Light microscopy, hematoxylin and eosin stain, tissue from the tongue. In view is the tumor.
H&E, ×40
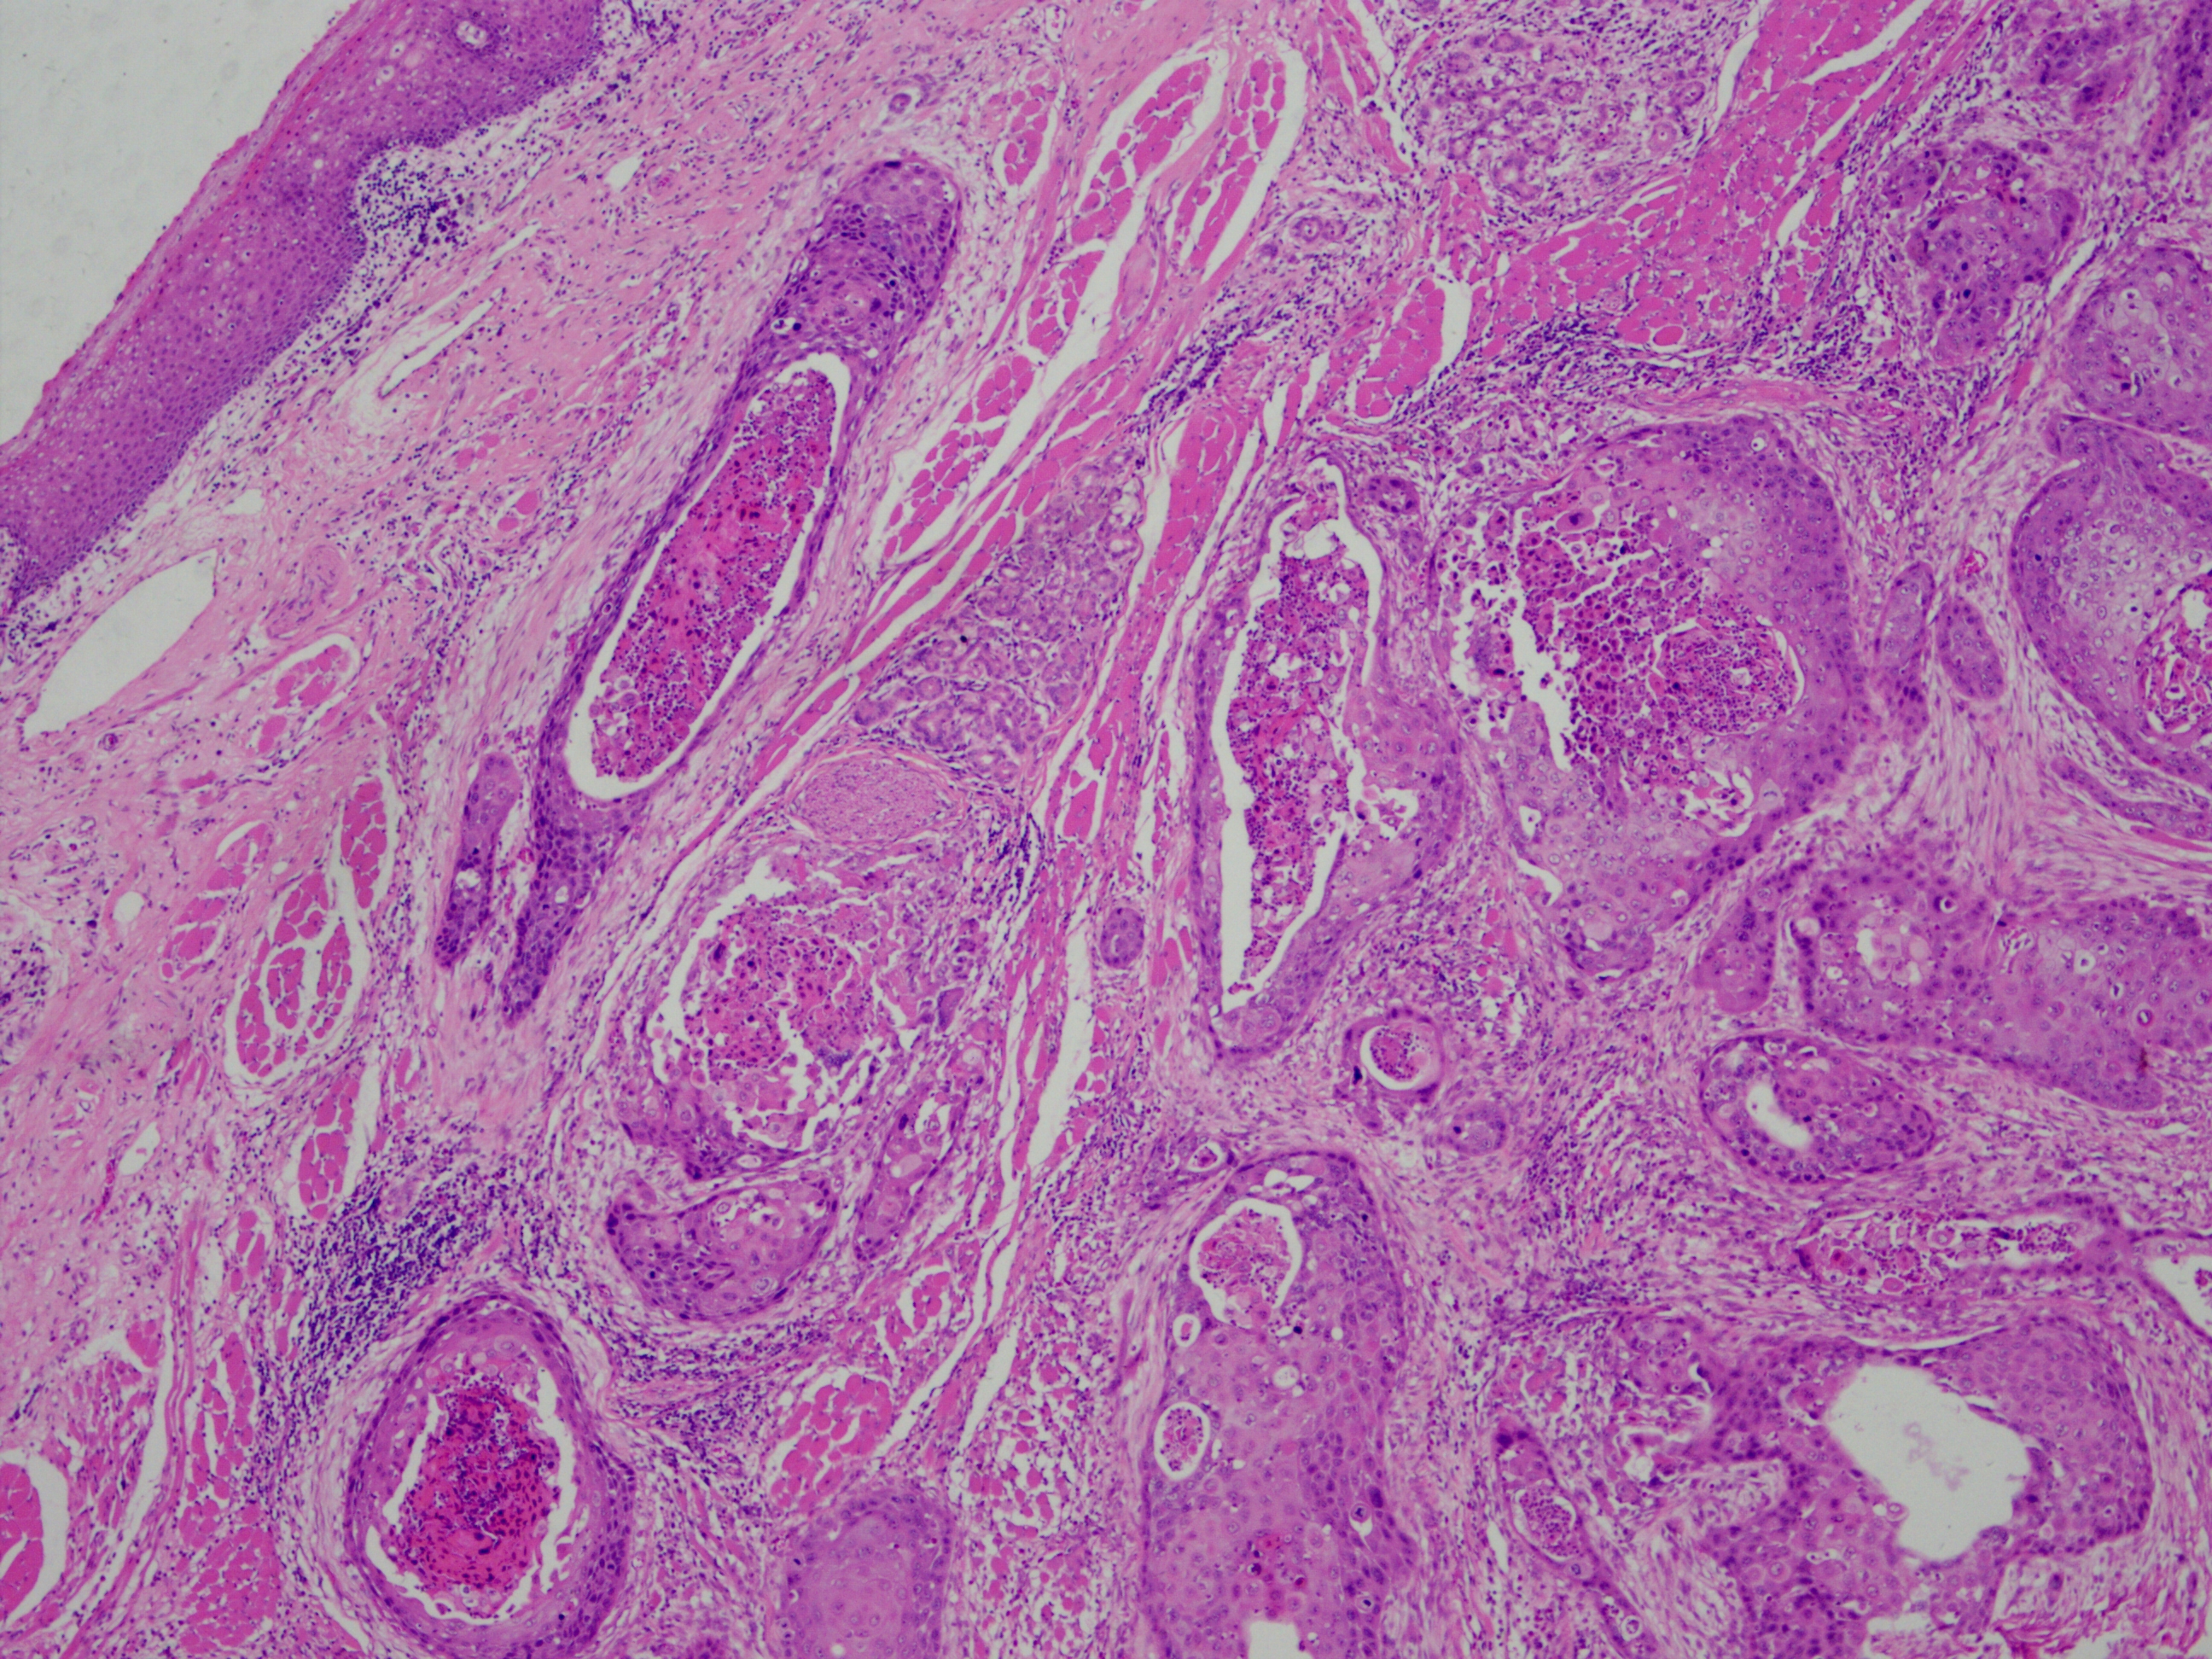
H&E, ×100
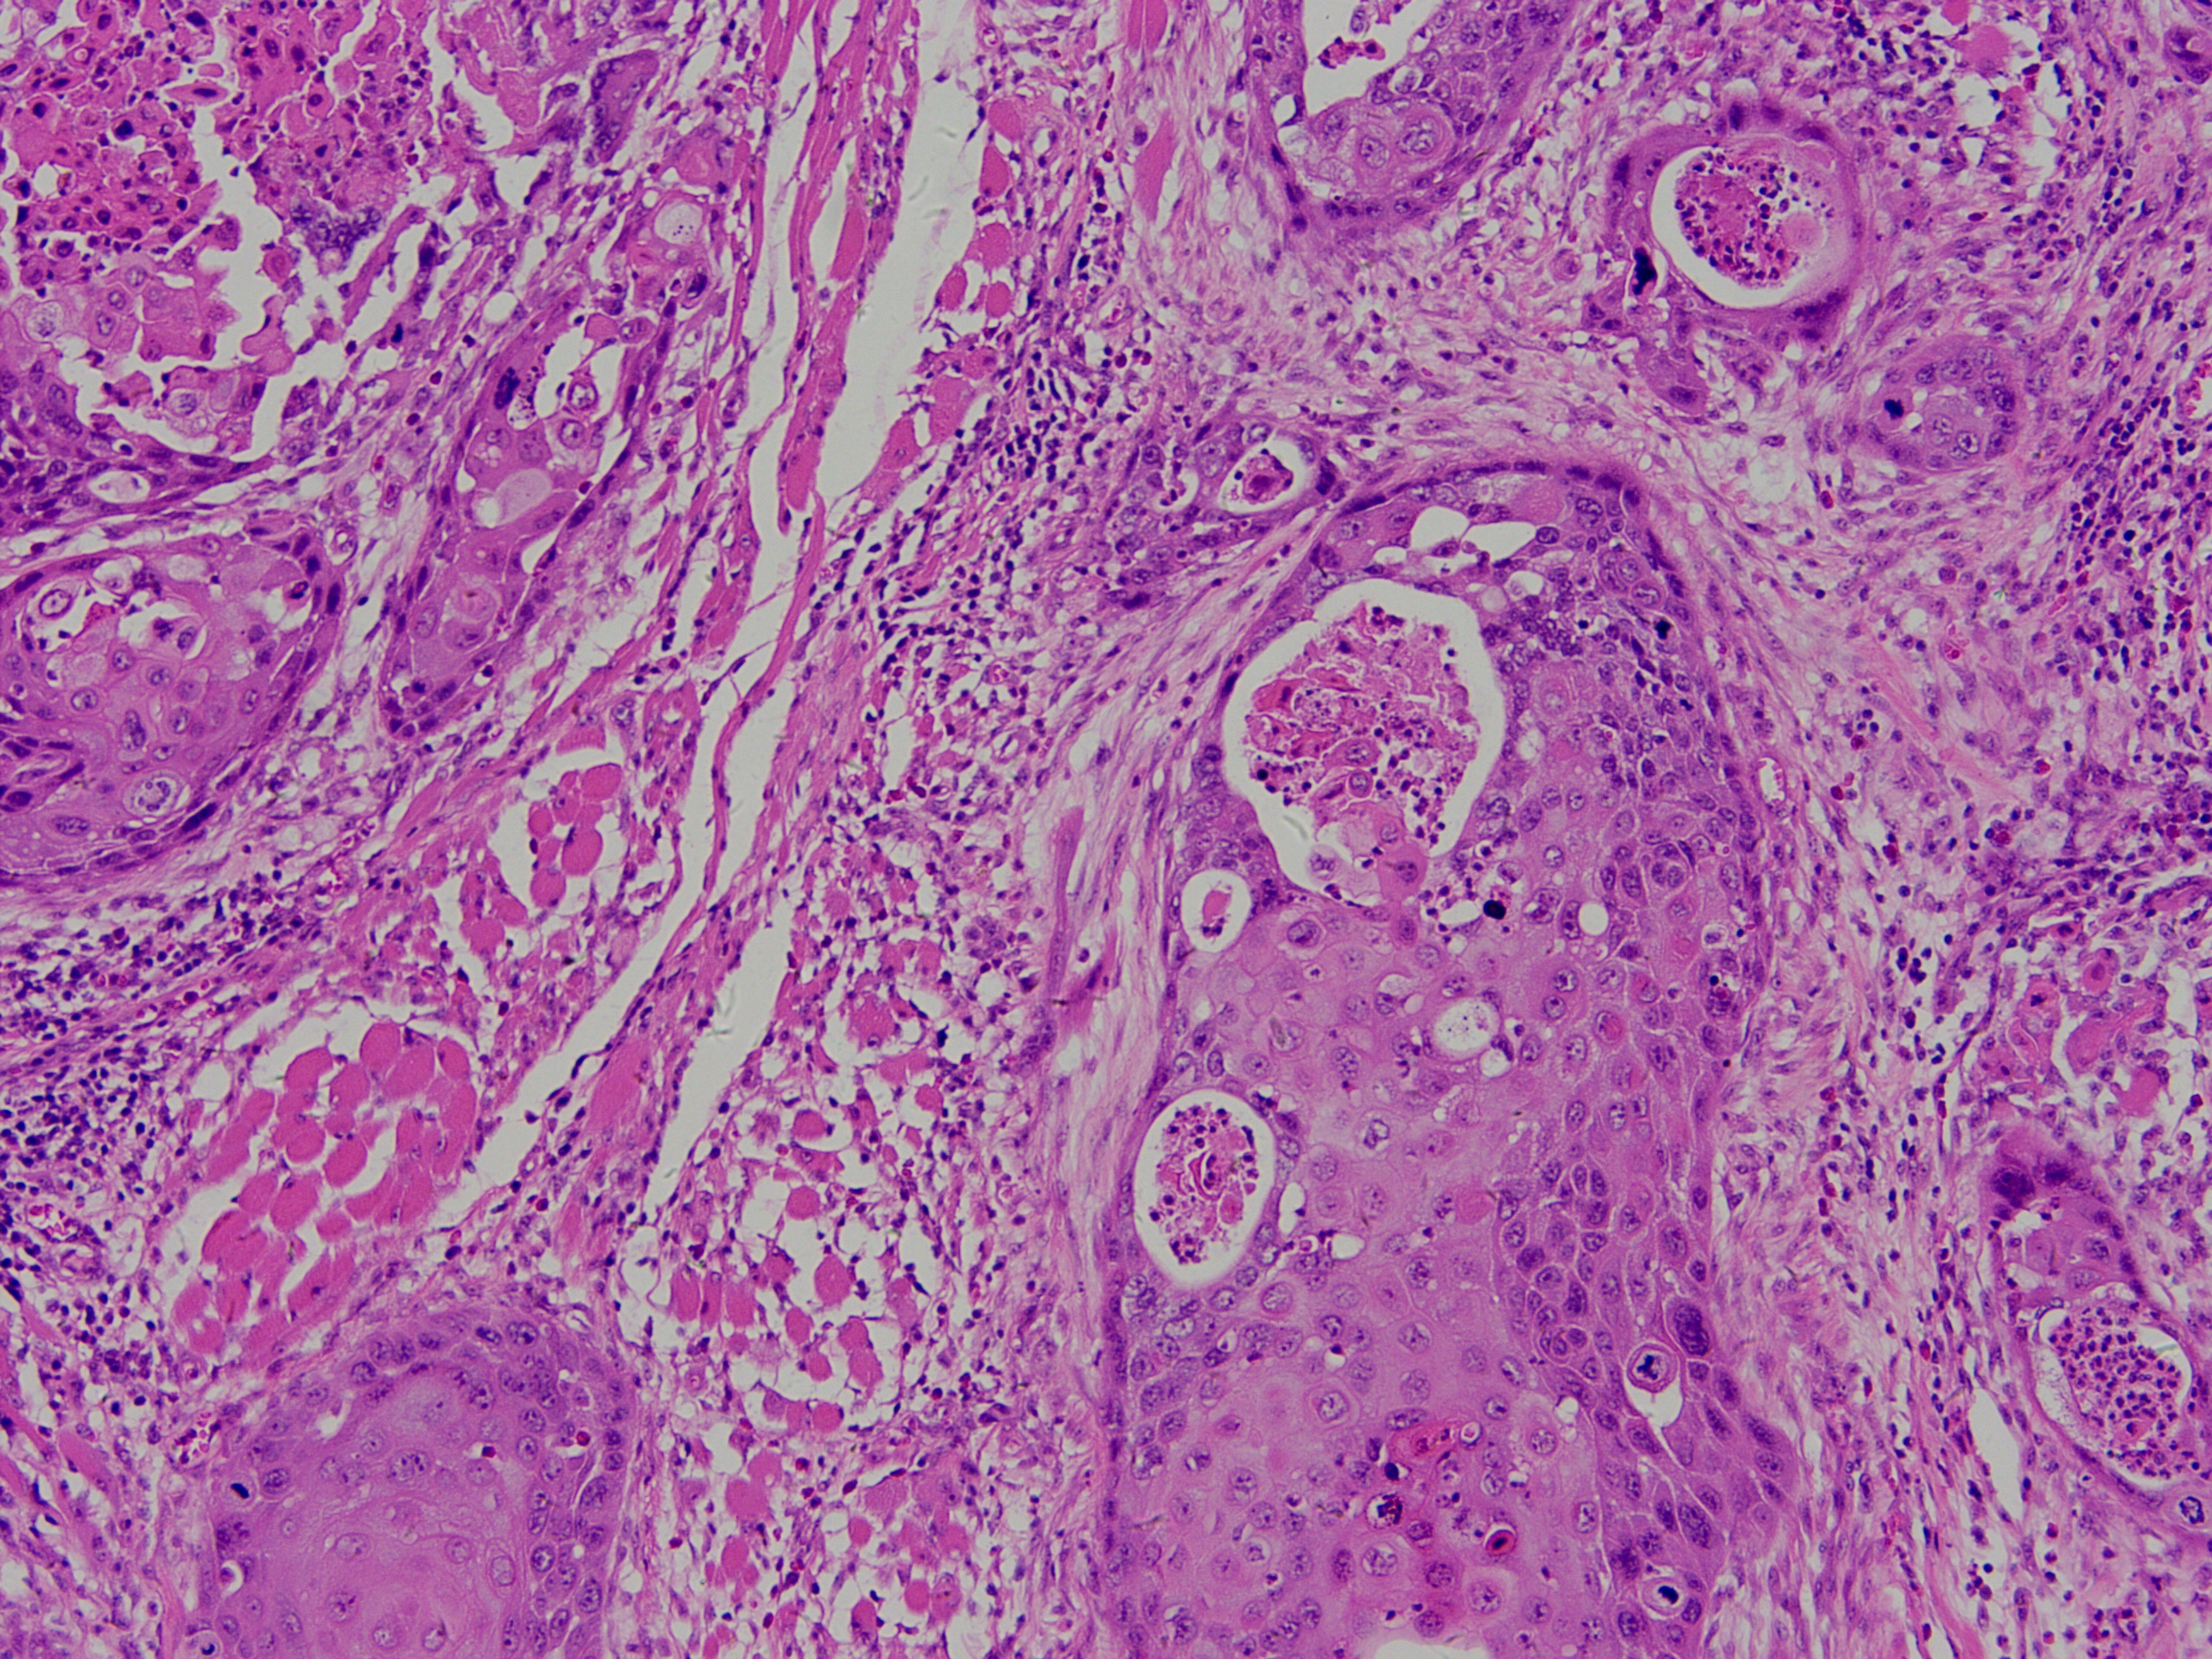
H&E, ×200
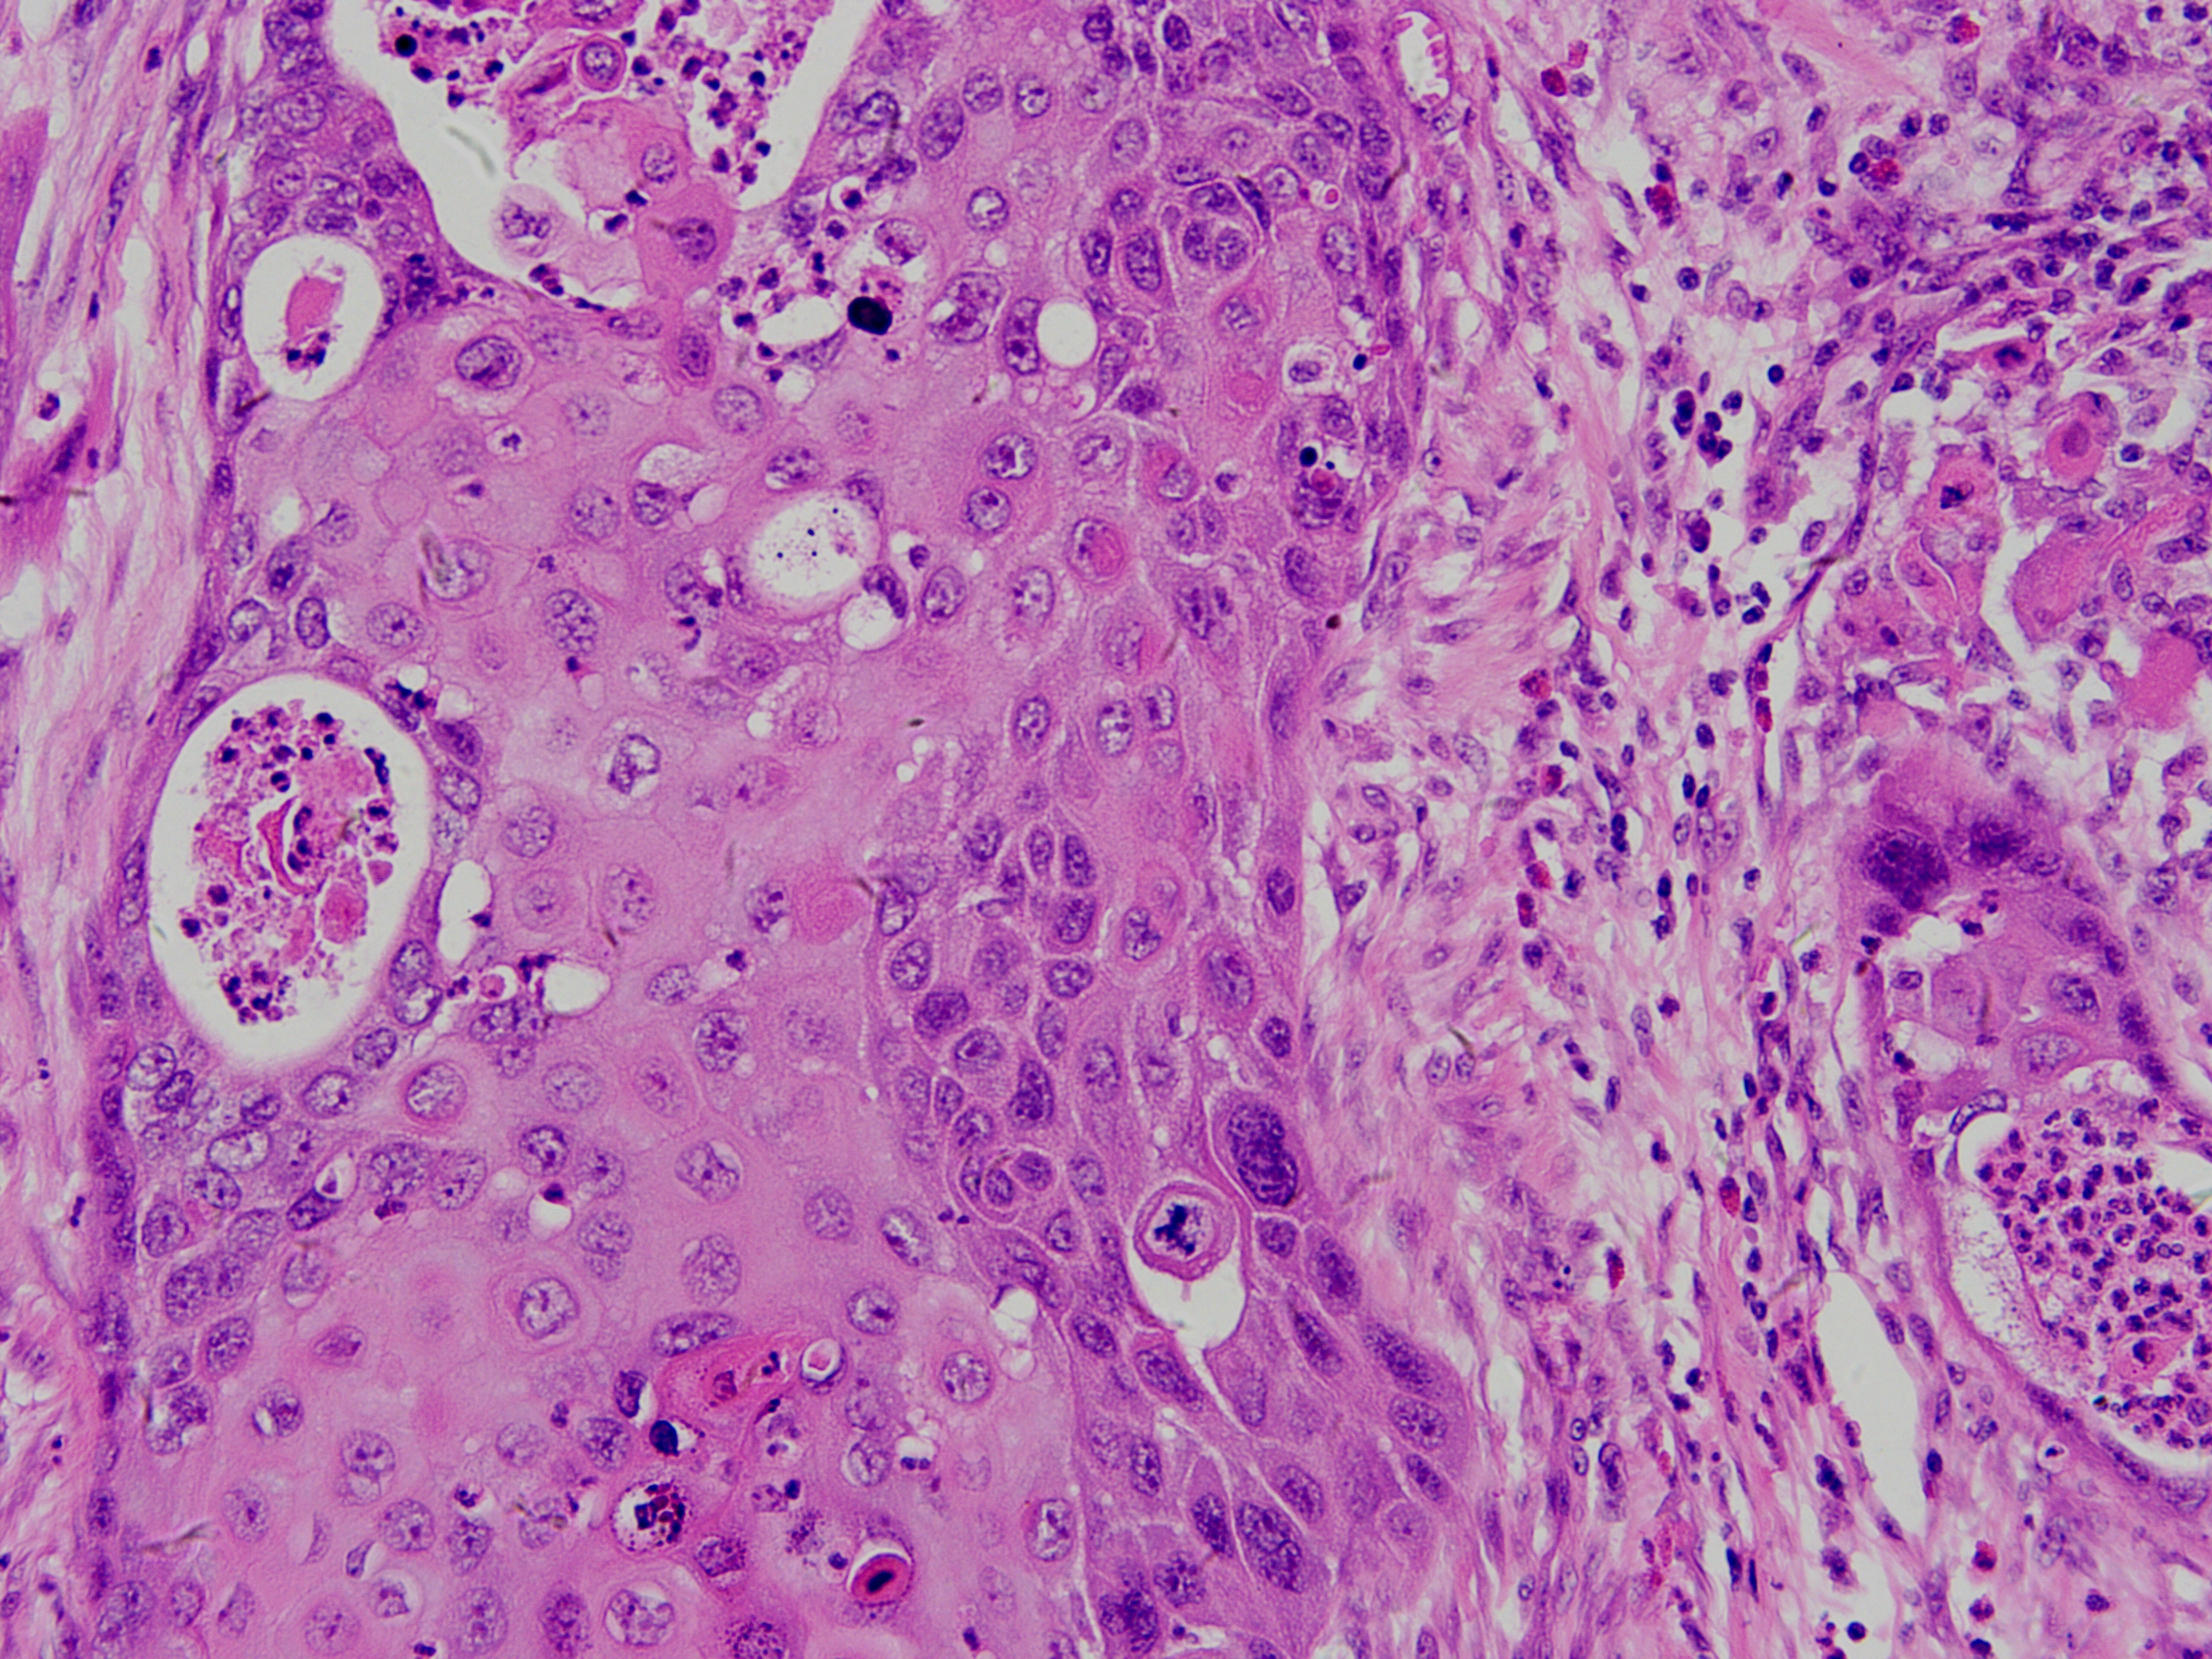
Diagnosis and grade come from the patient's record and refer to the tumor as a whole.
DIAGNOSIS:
Moderately differentiated oral squamous cell carcinoma.